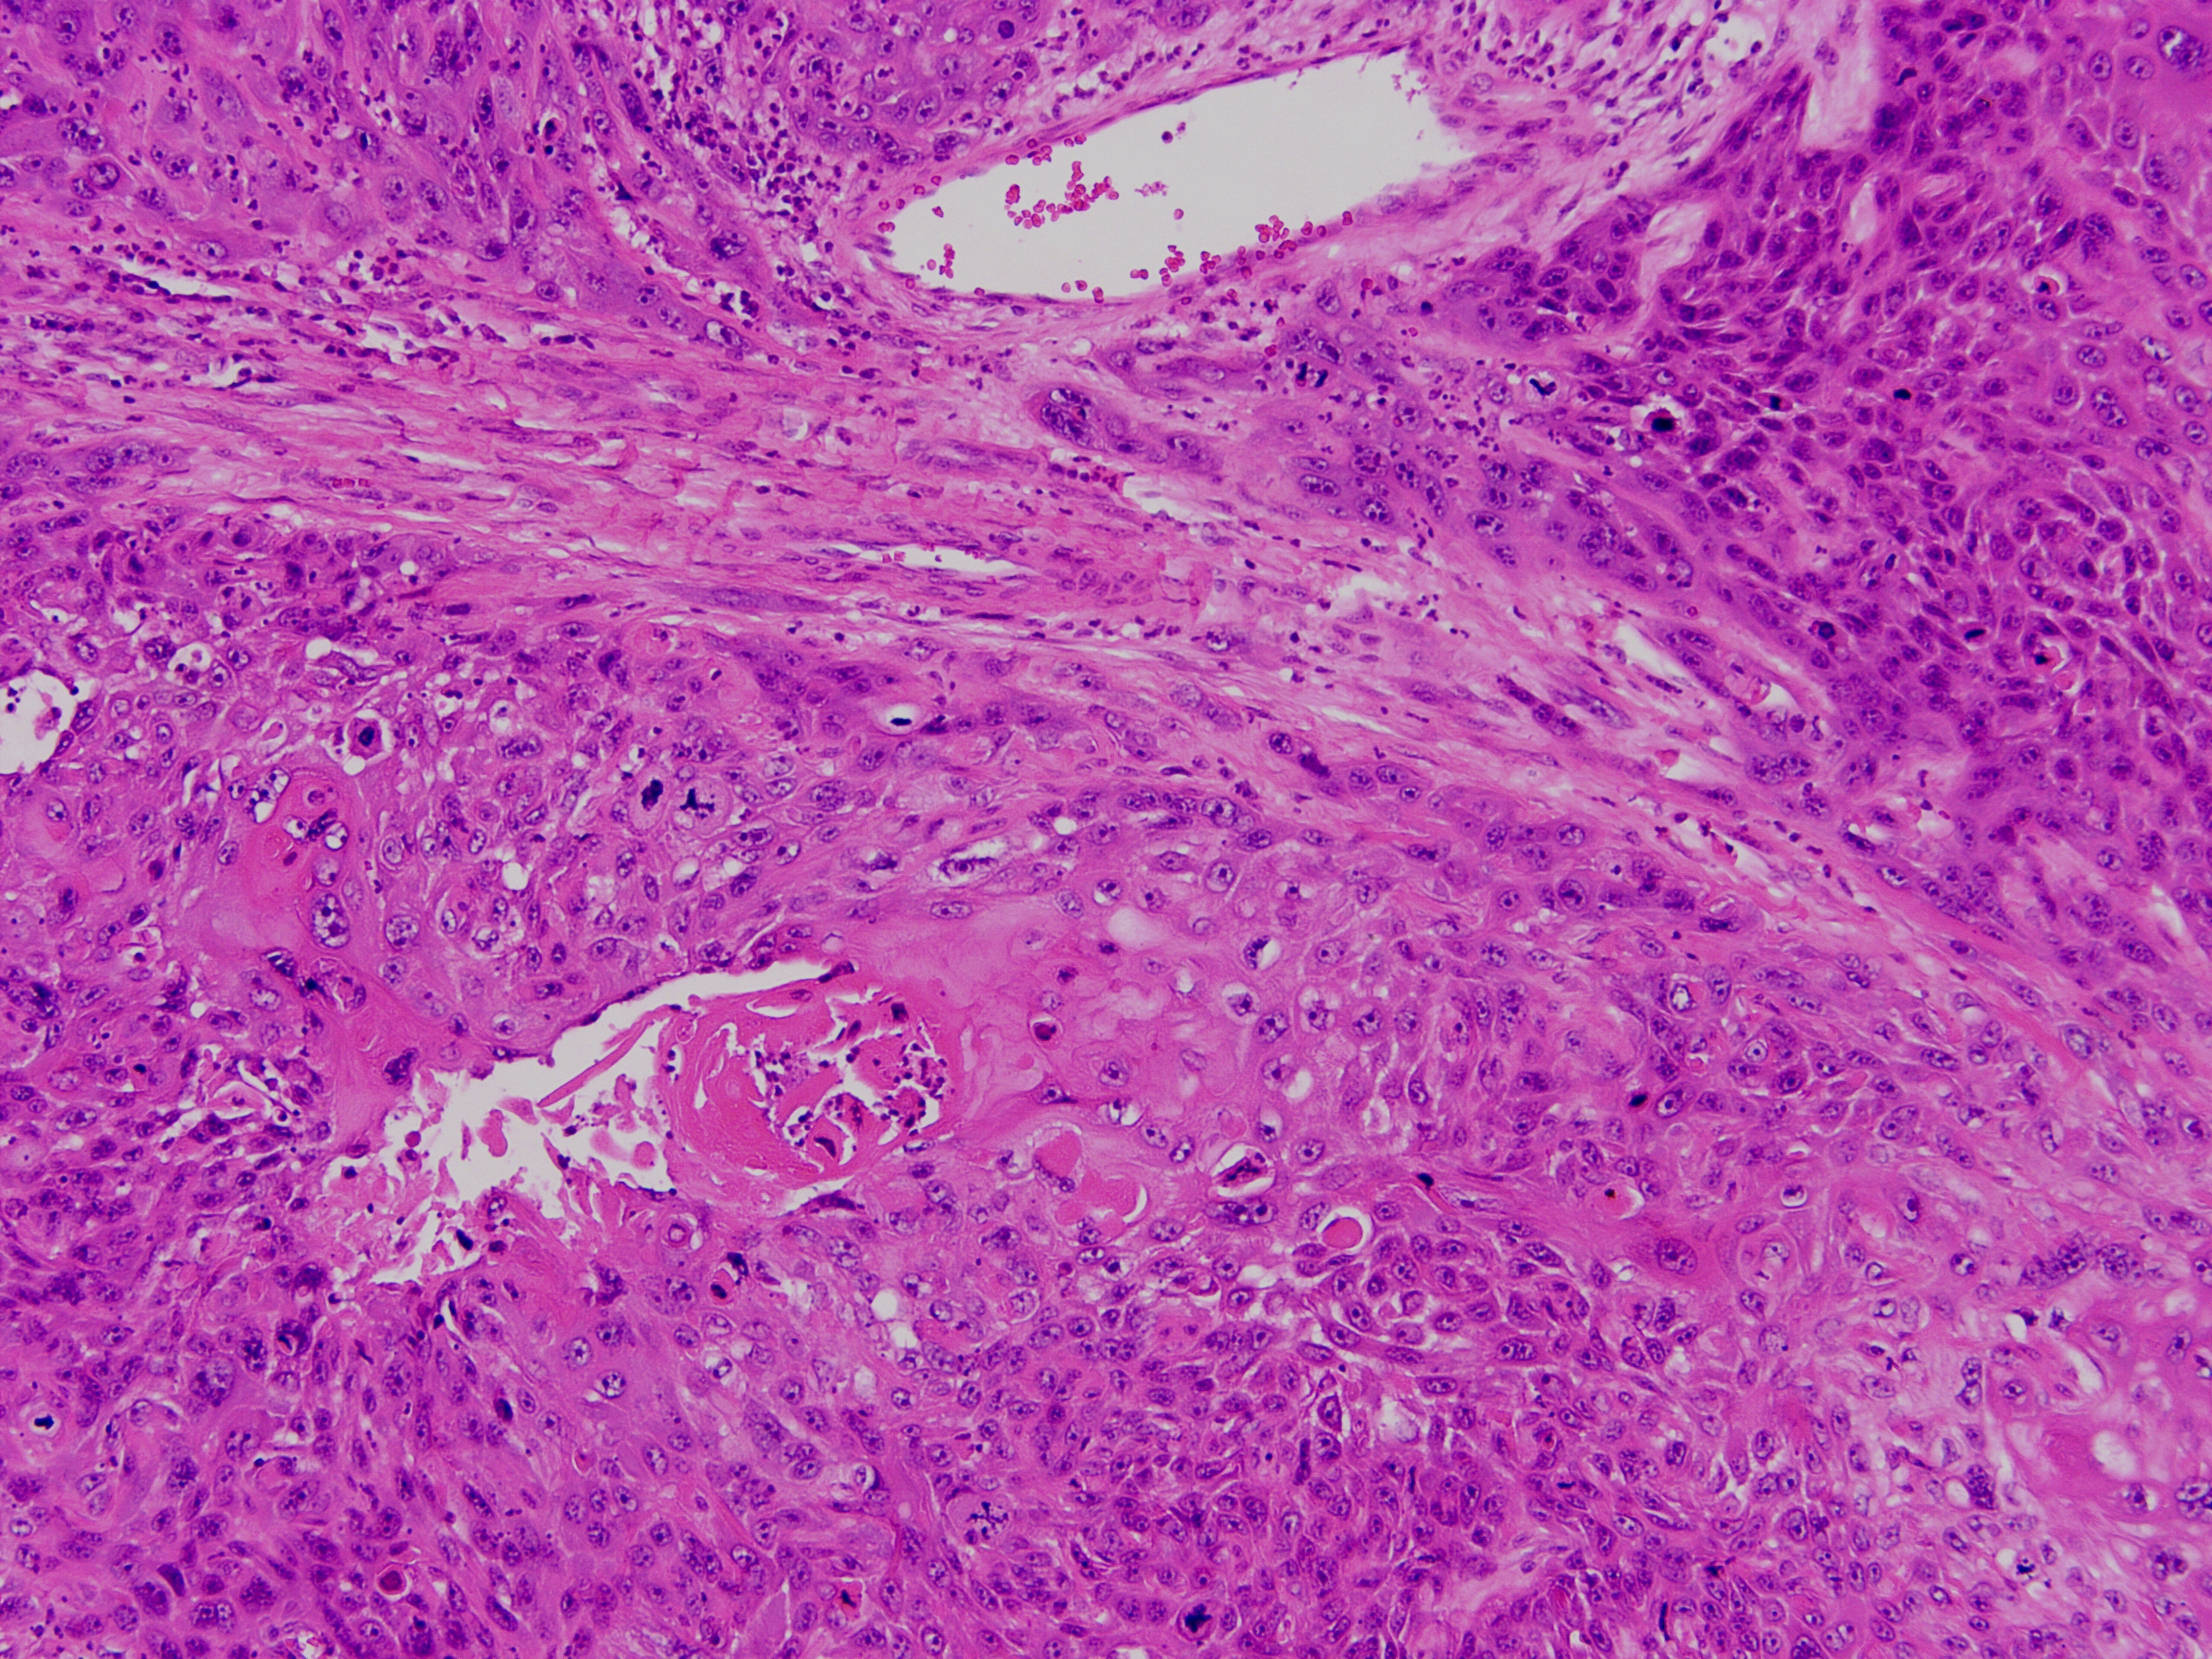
Image 1: H&E stain, total magnification 100×.
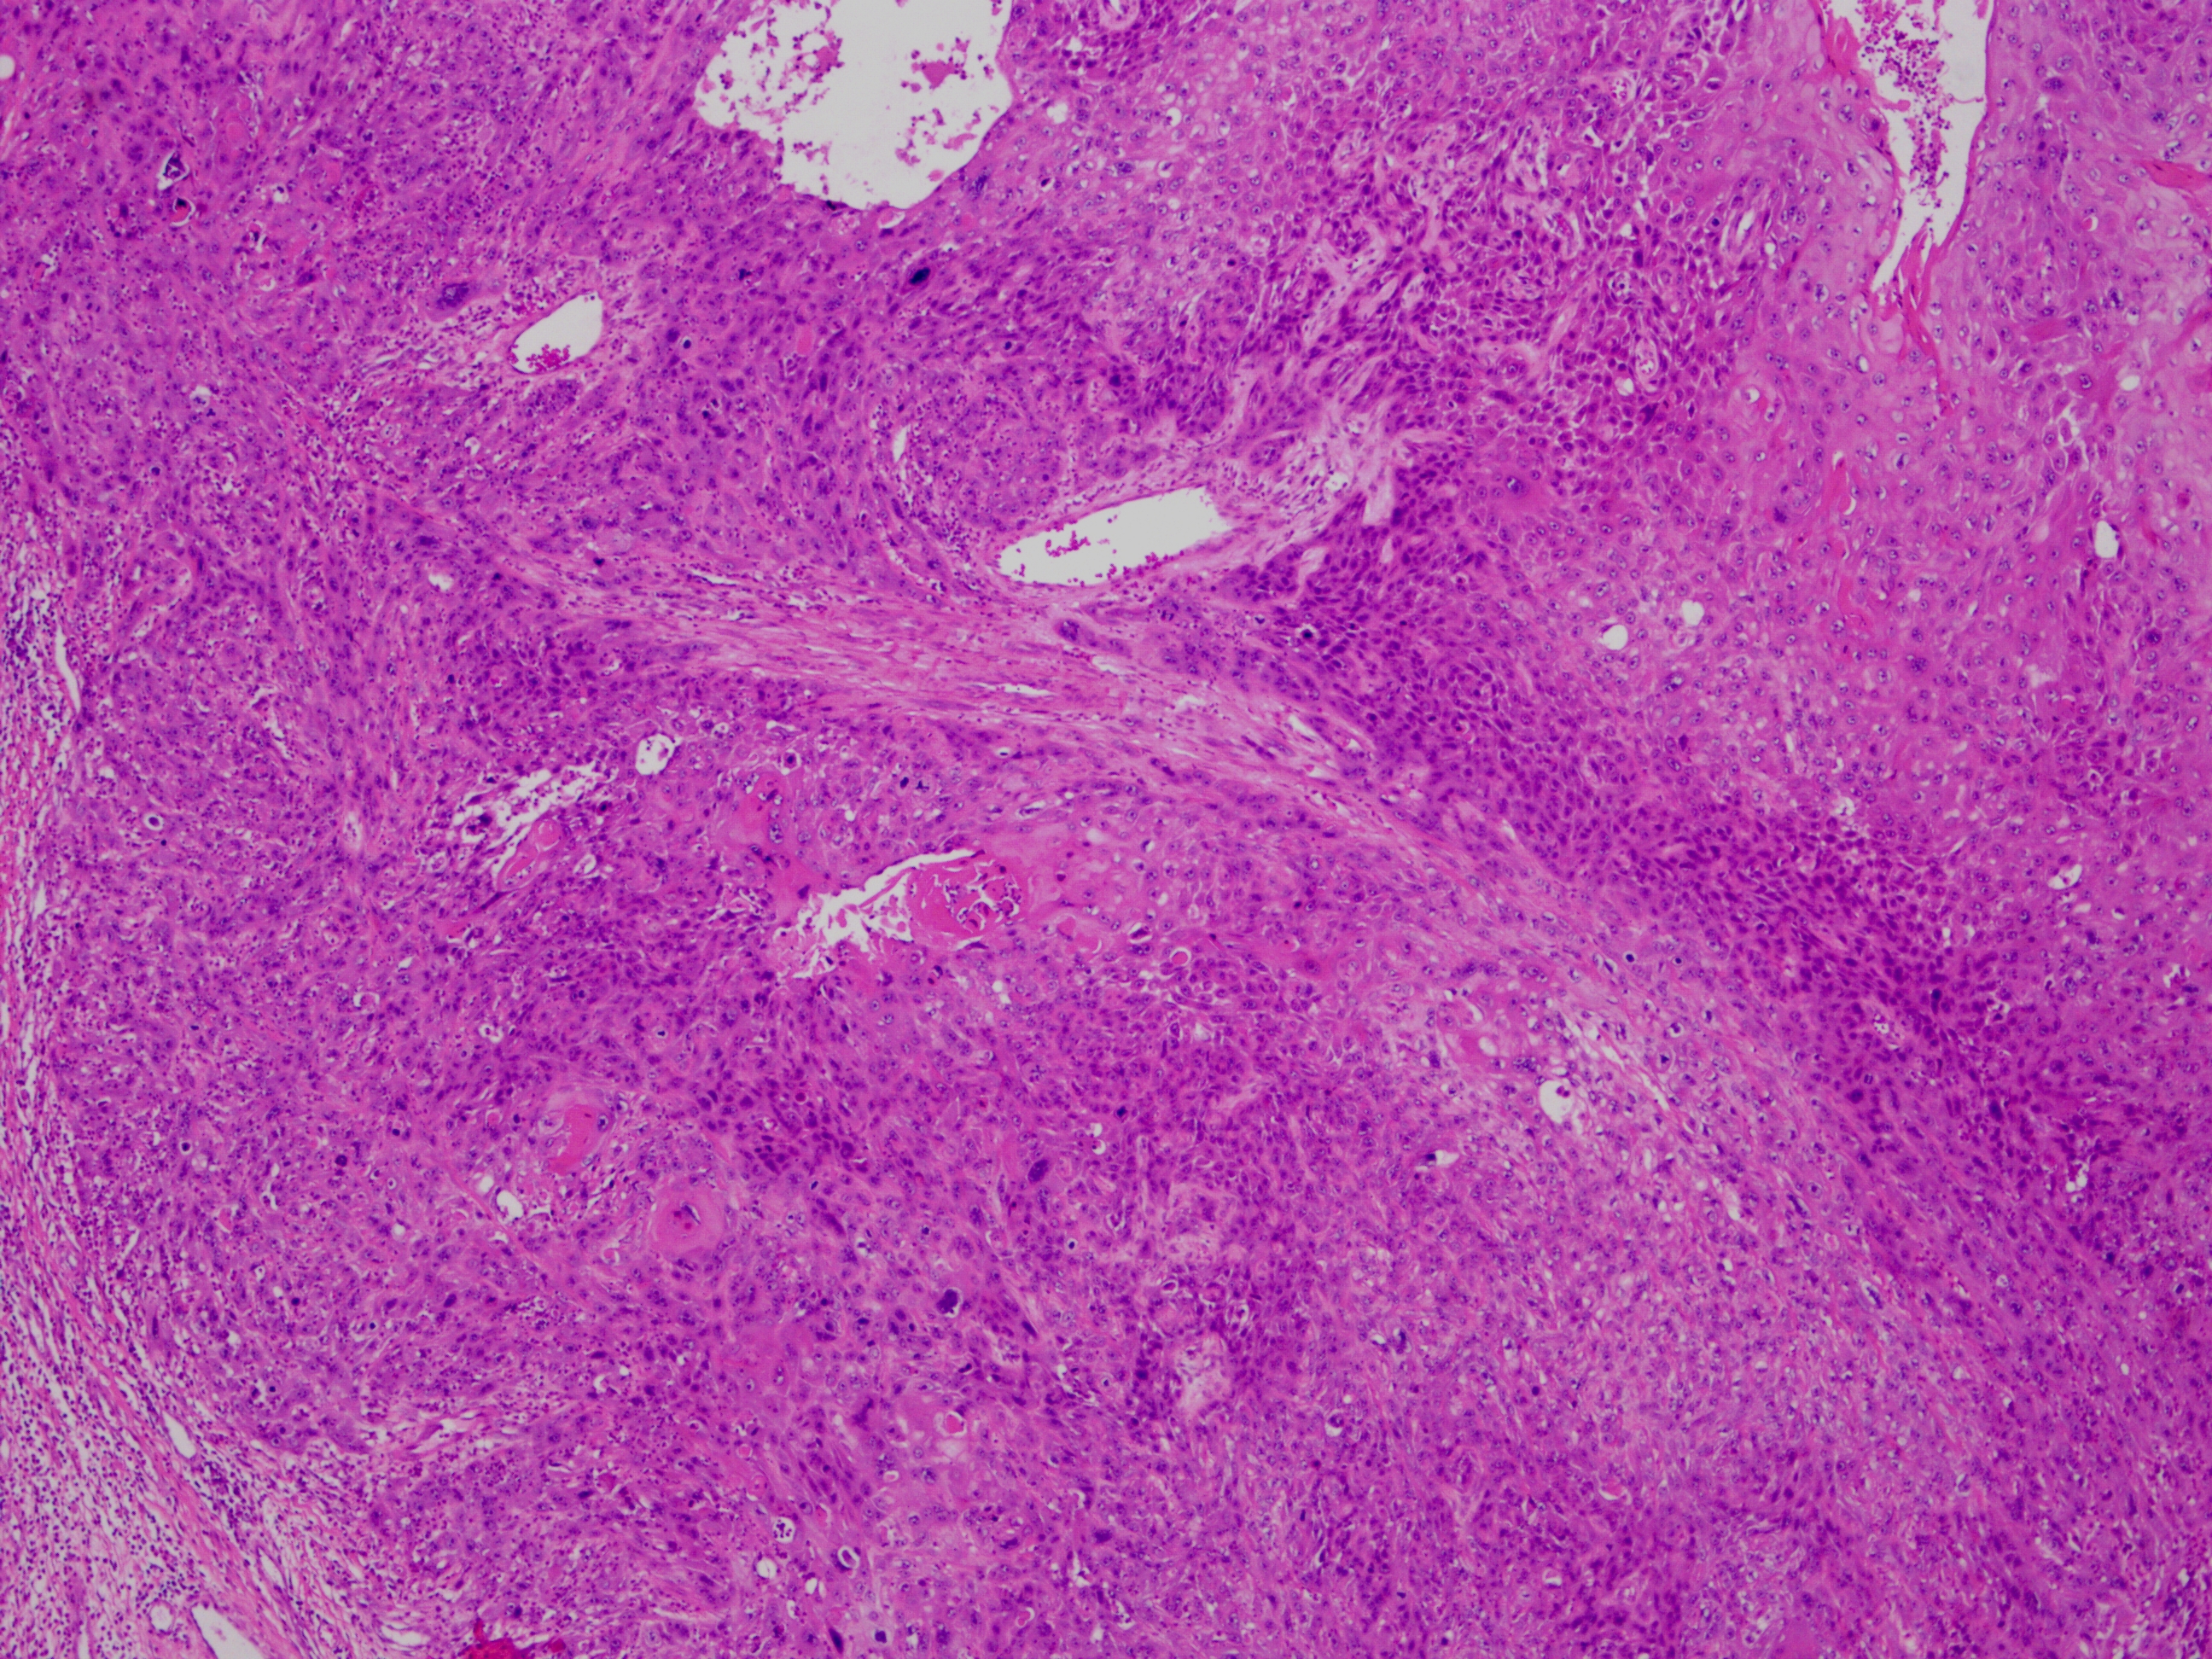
Image 2: H&E stain, total magnification 40×.
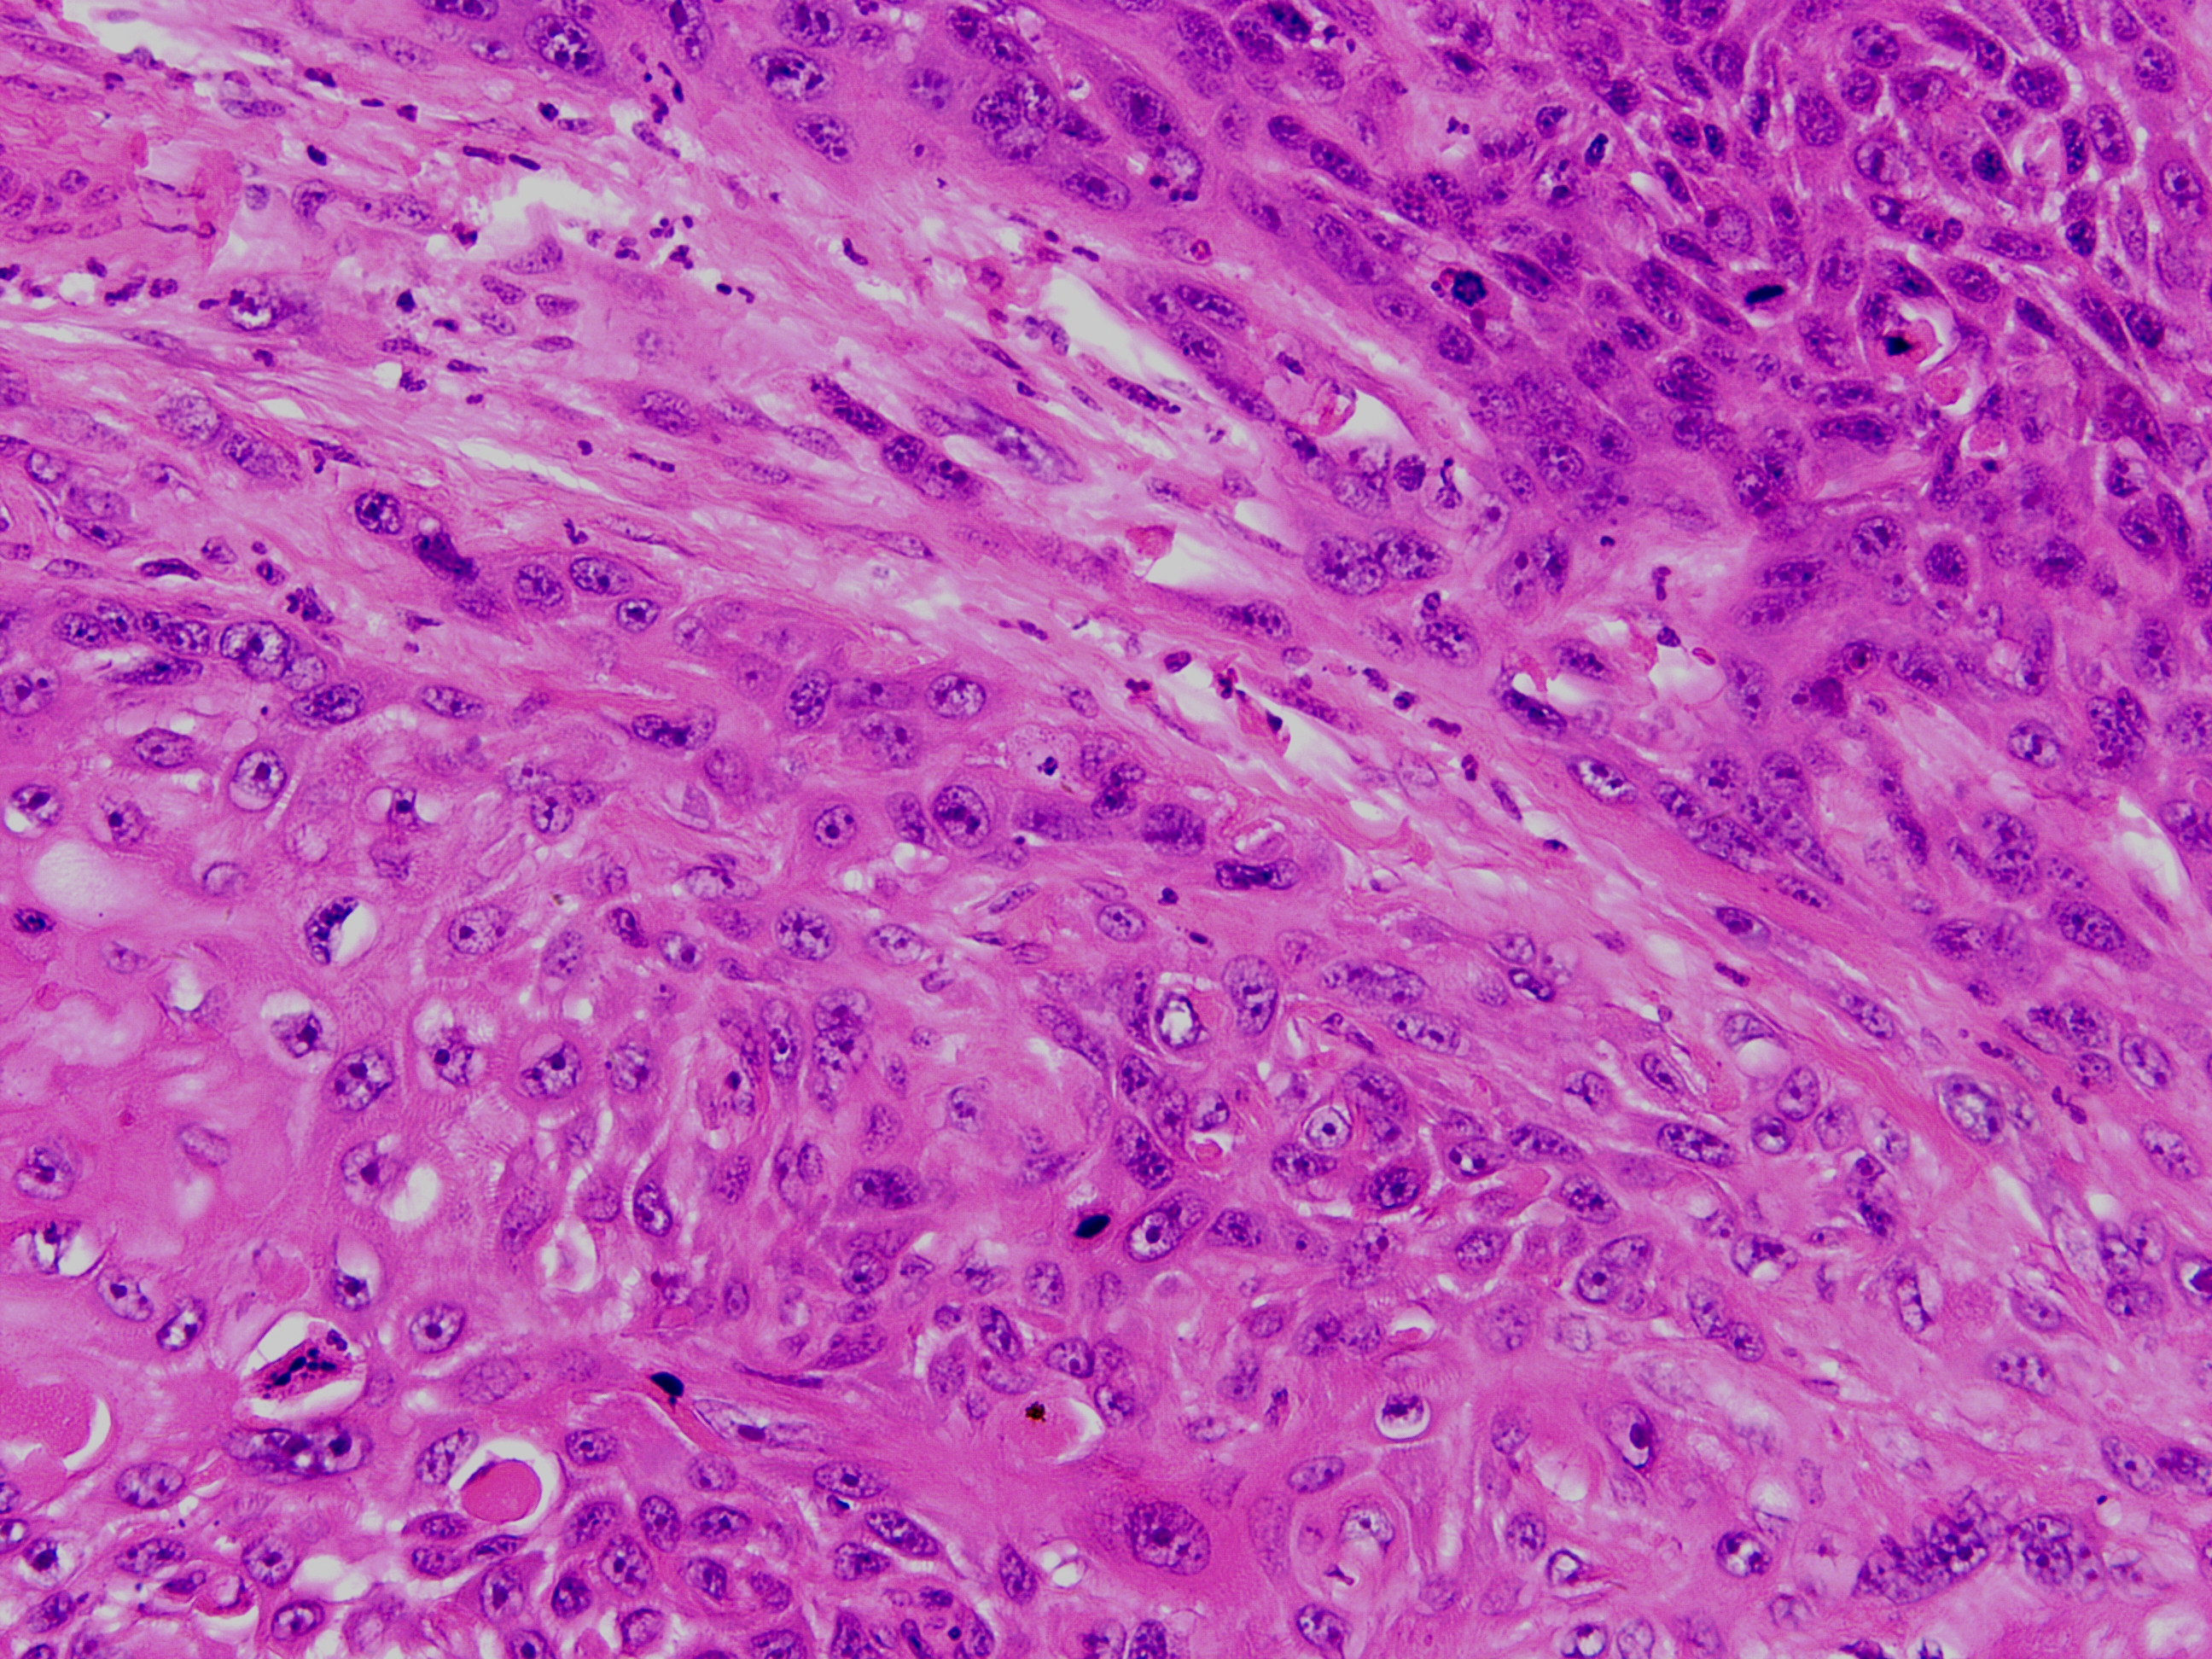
Image 3: H&E stain, total magnification 200×.
Formalin-fixed, paraffin-embedded tissue from the gingiva or jaw, stained with H&E; three microscope photos from the tumor core.
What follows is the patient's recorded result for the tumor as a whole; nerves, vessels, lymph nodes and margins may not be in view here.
The patient's tumor was reported as moderately differentiated oral squamous cell carcinoma. The record shows no perineural invasion, vascular invasion or regional lymph node metastasis. The surgical margin was clear of tumor.